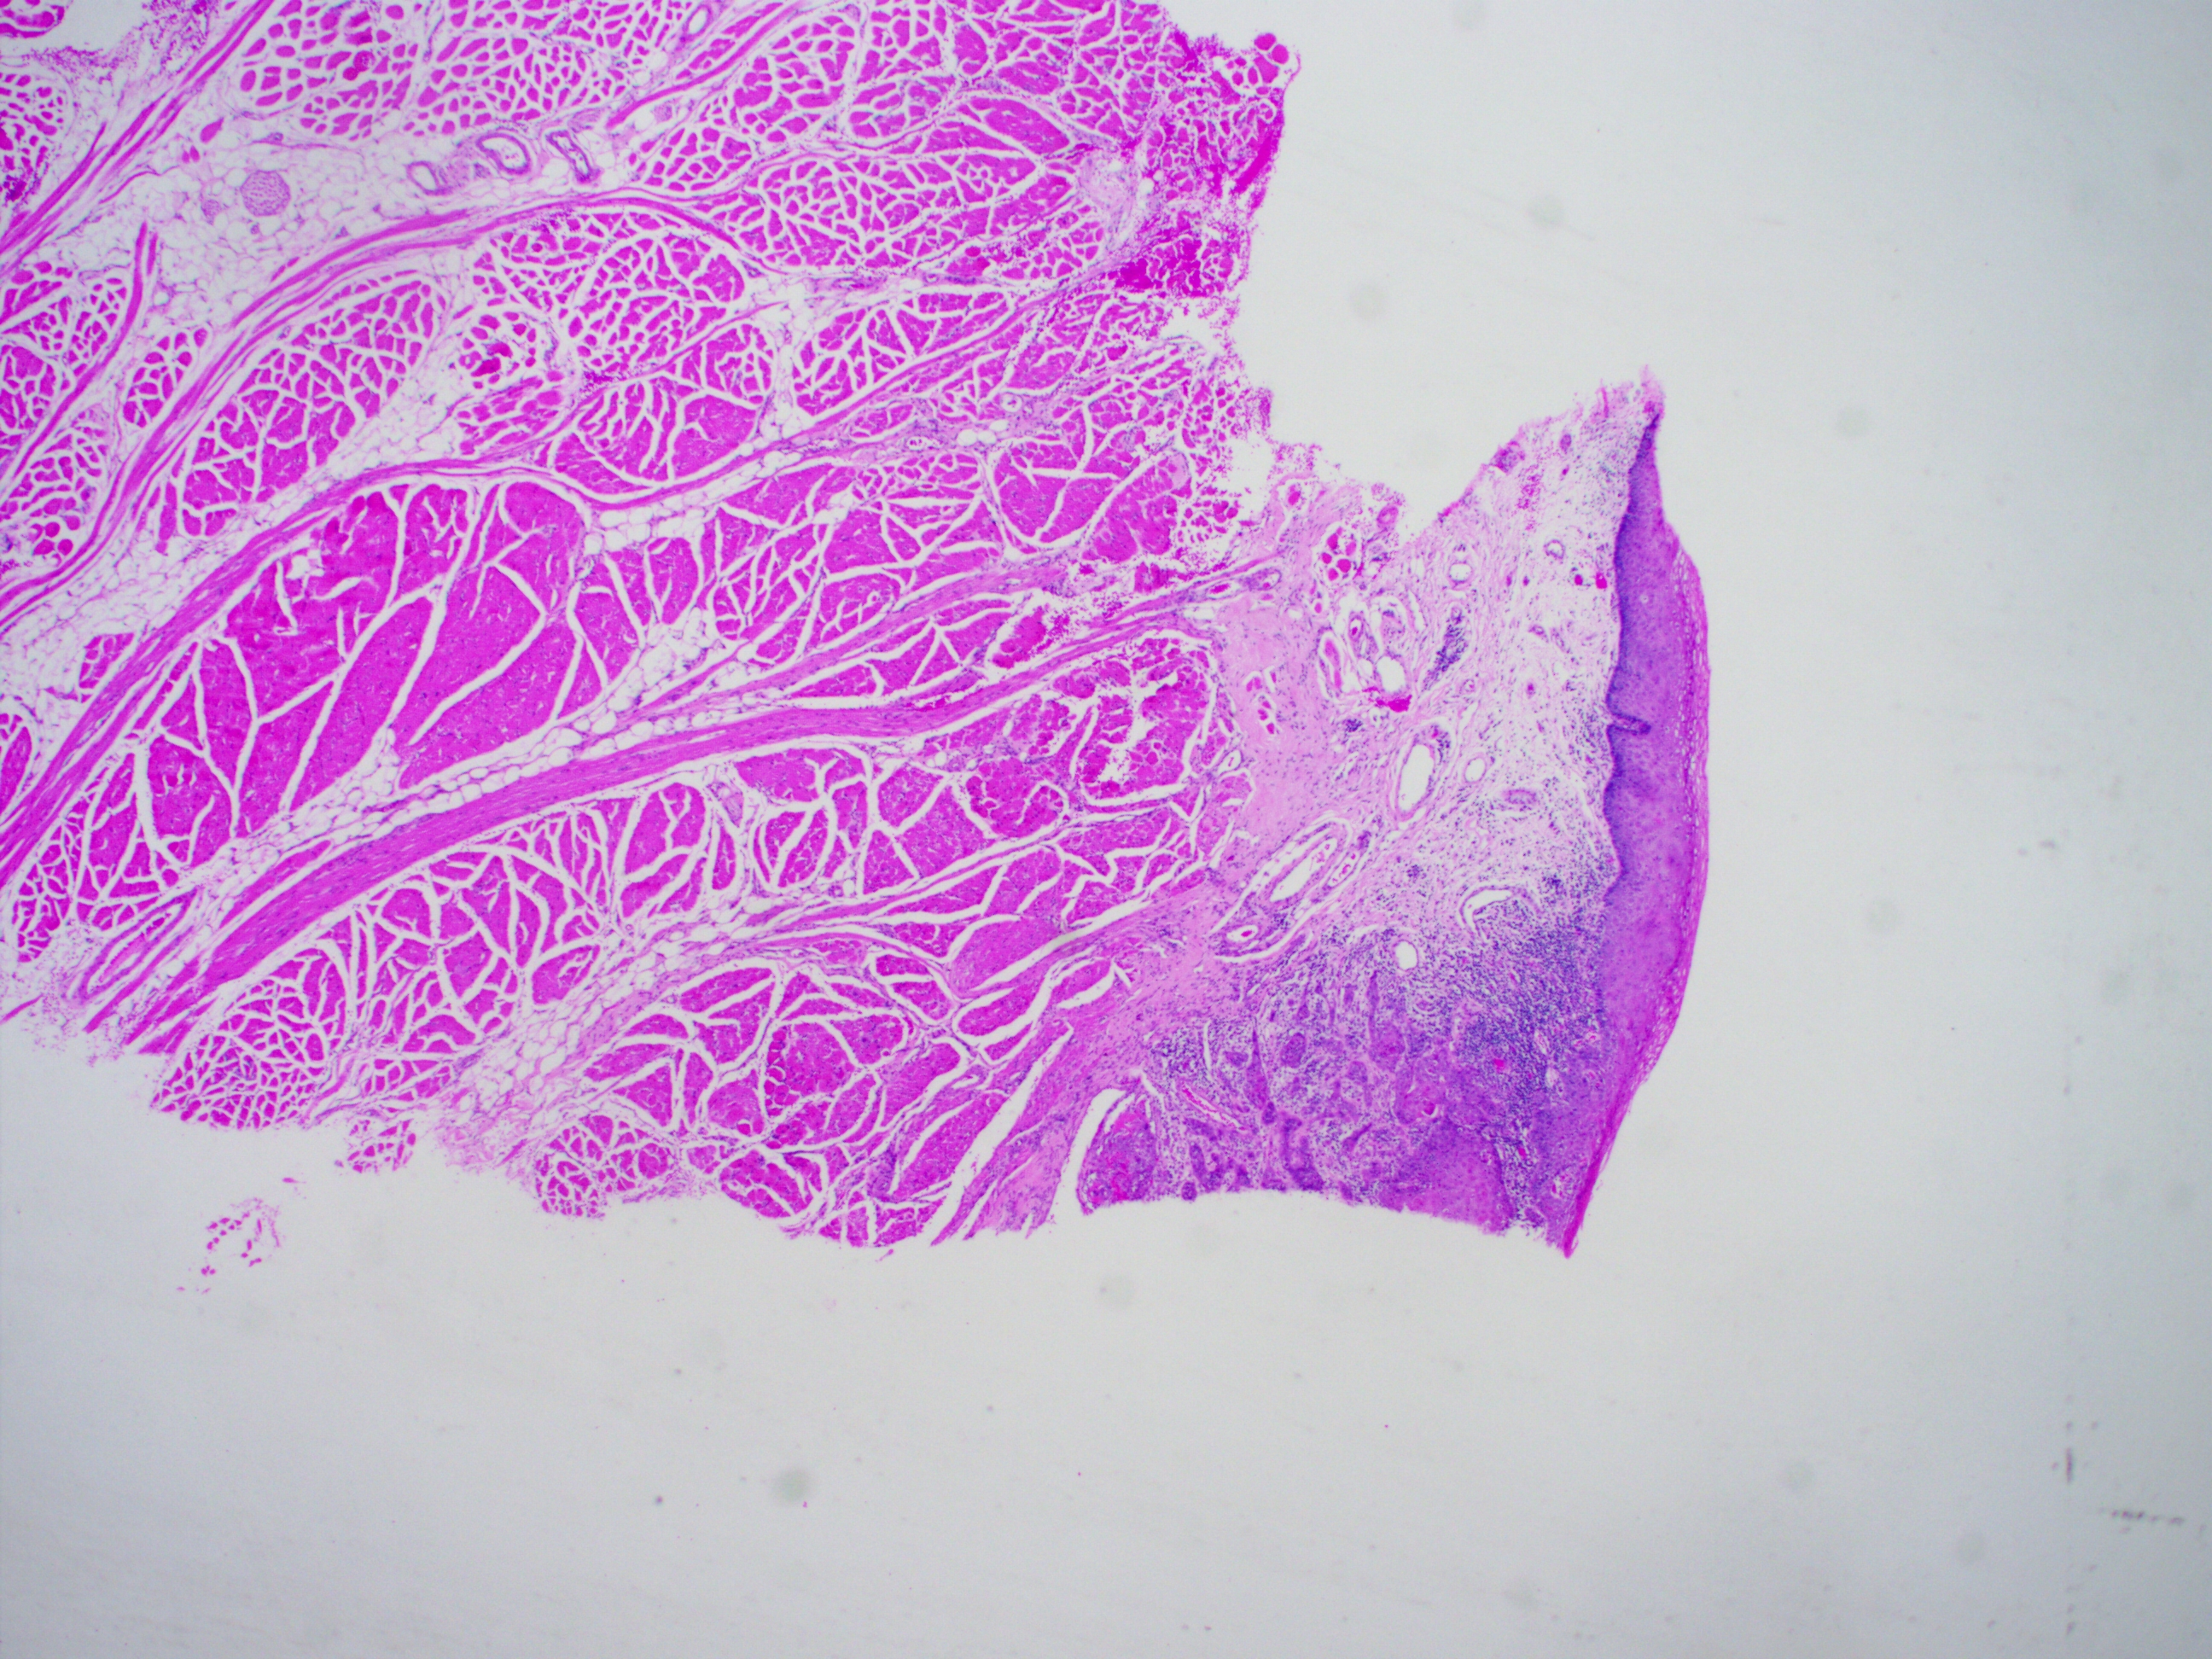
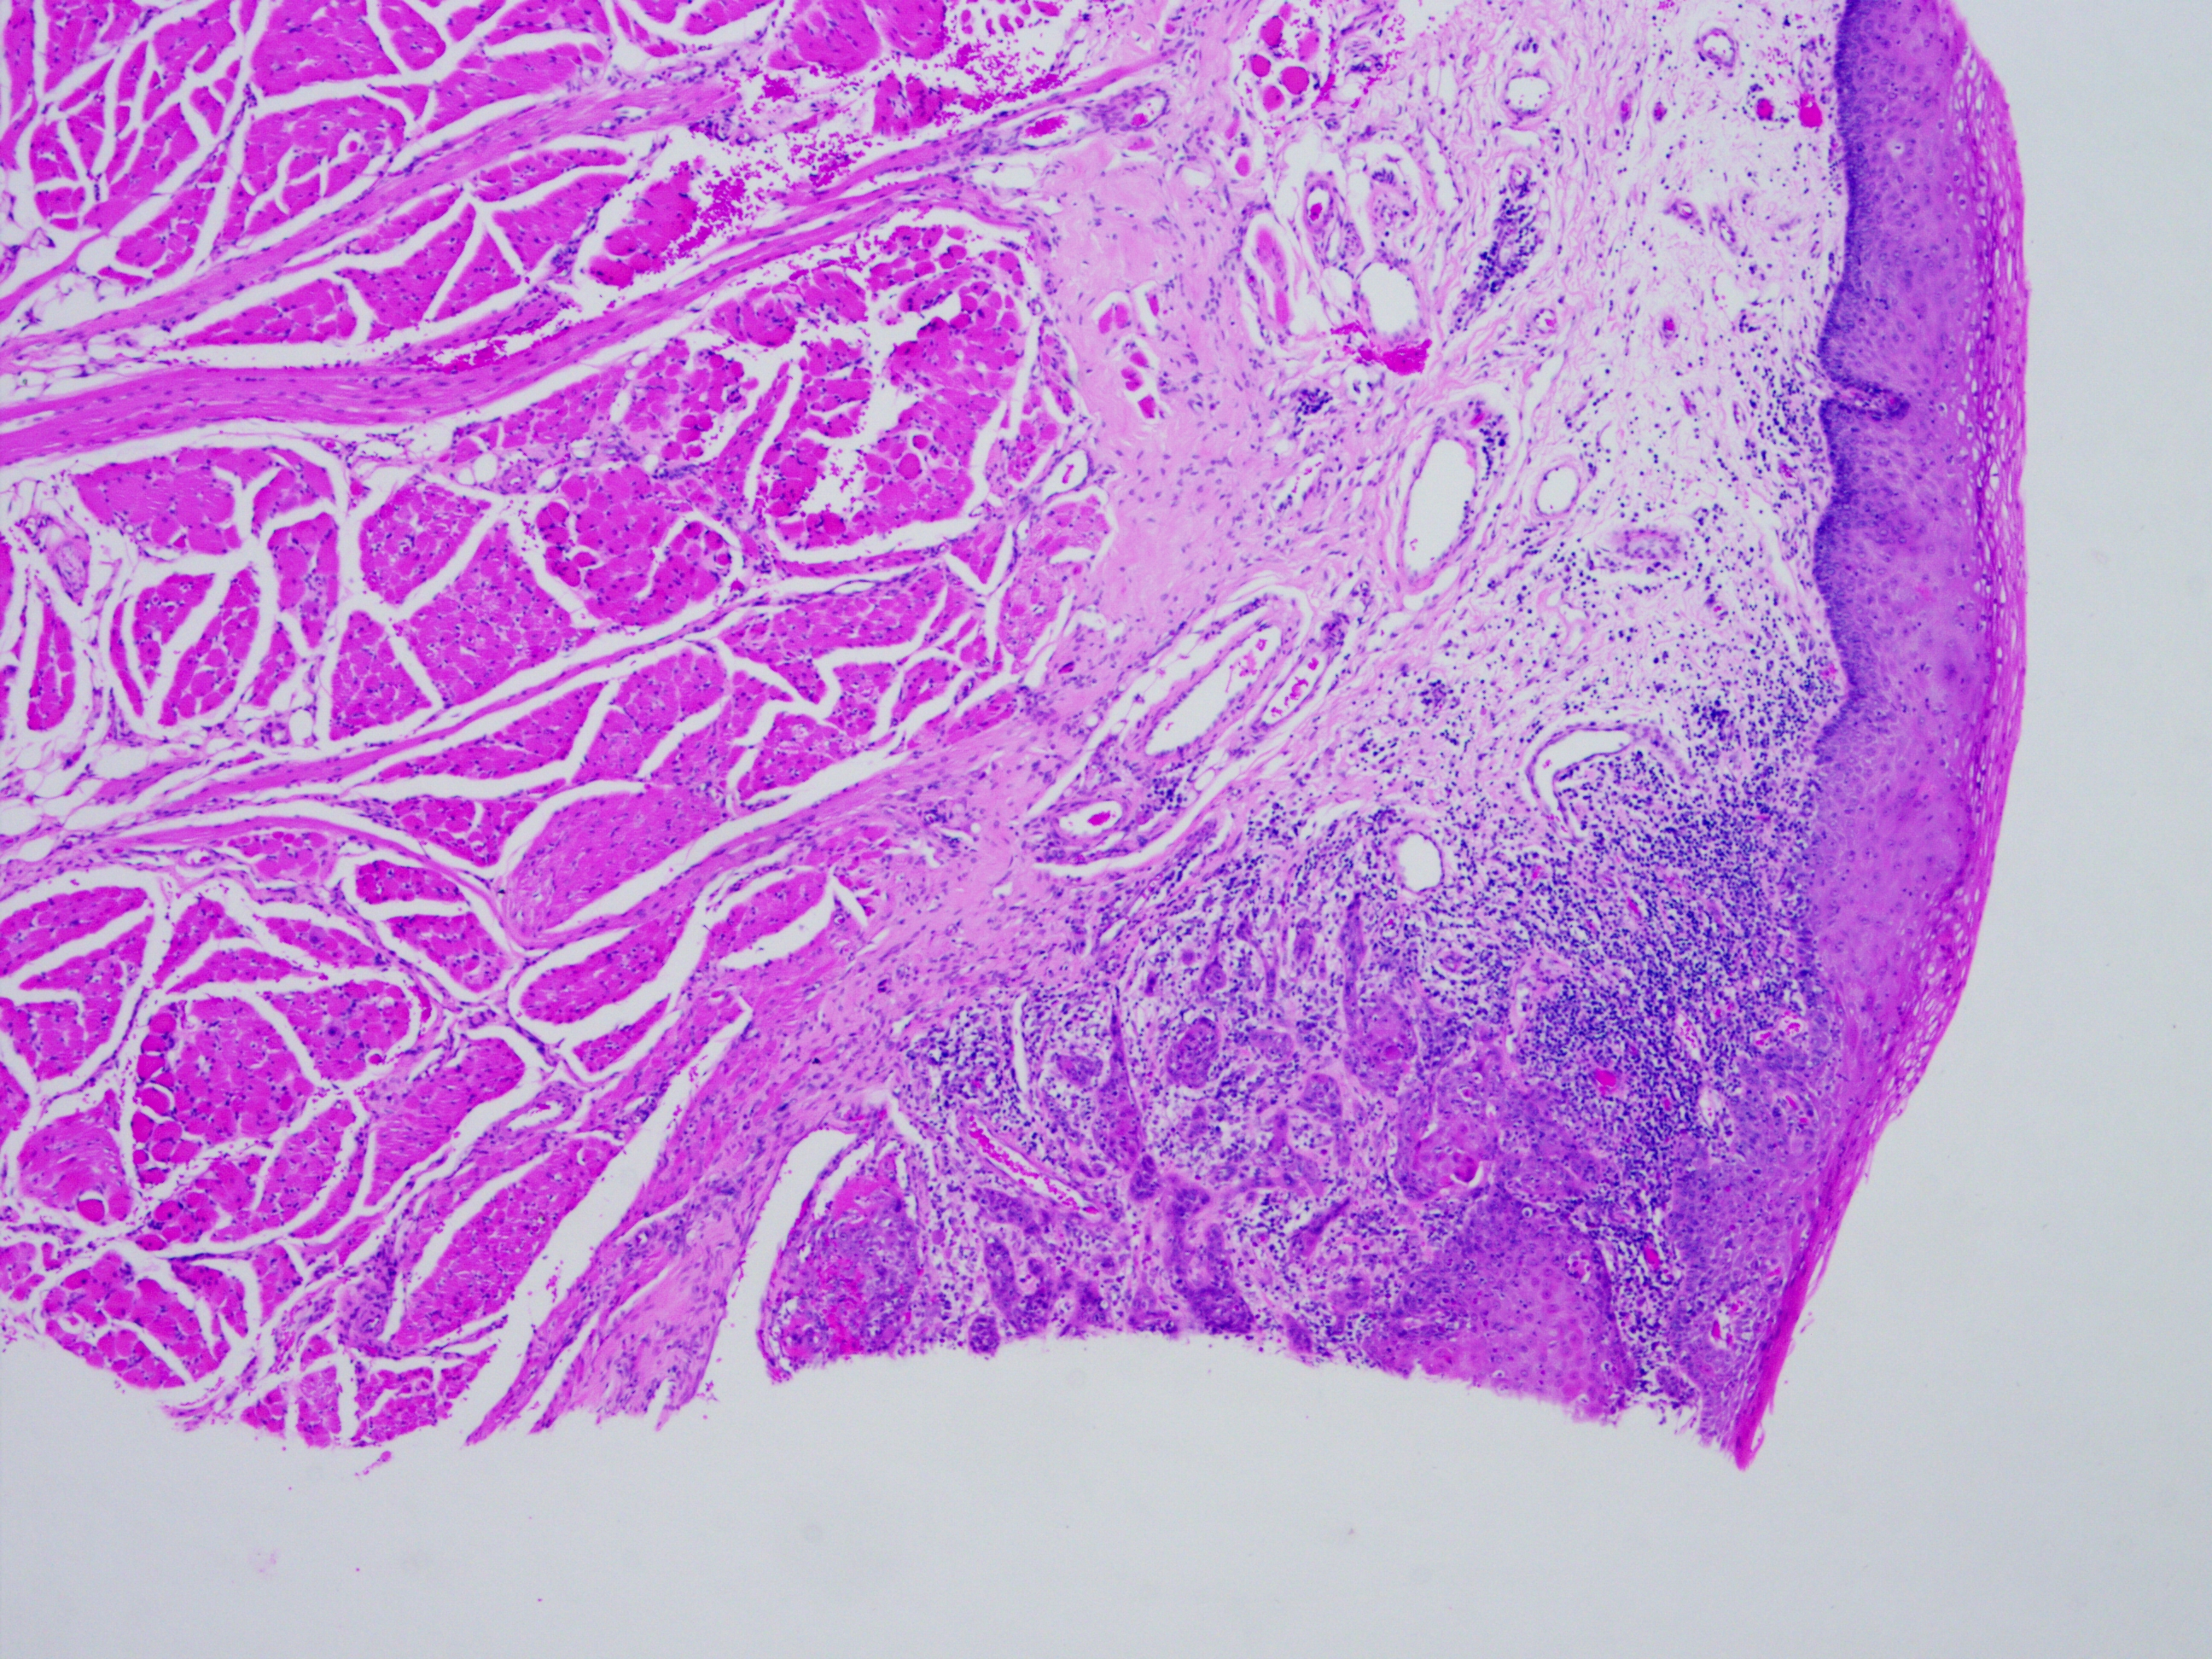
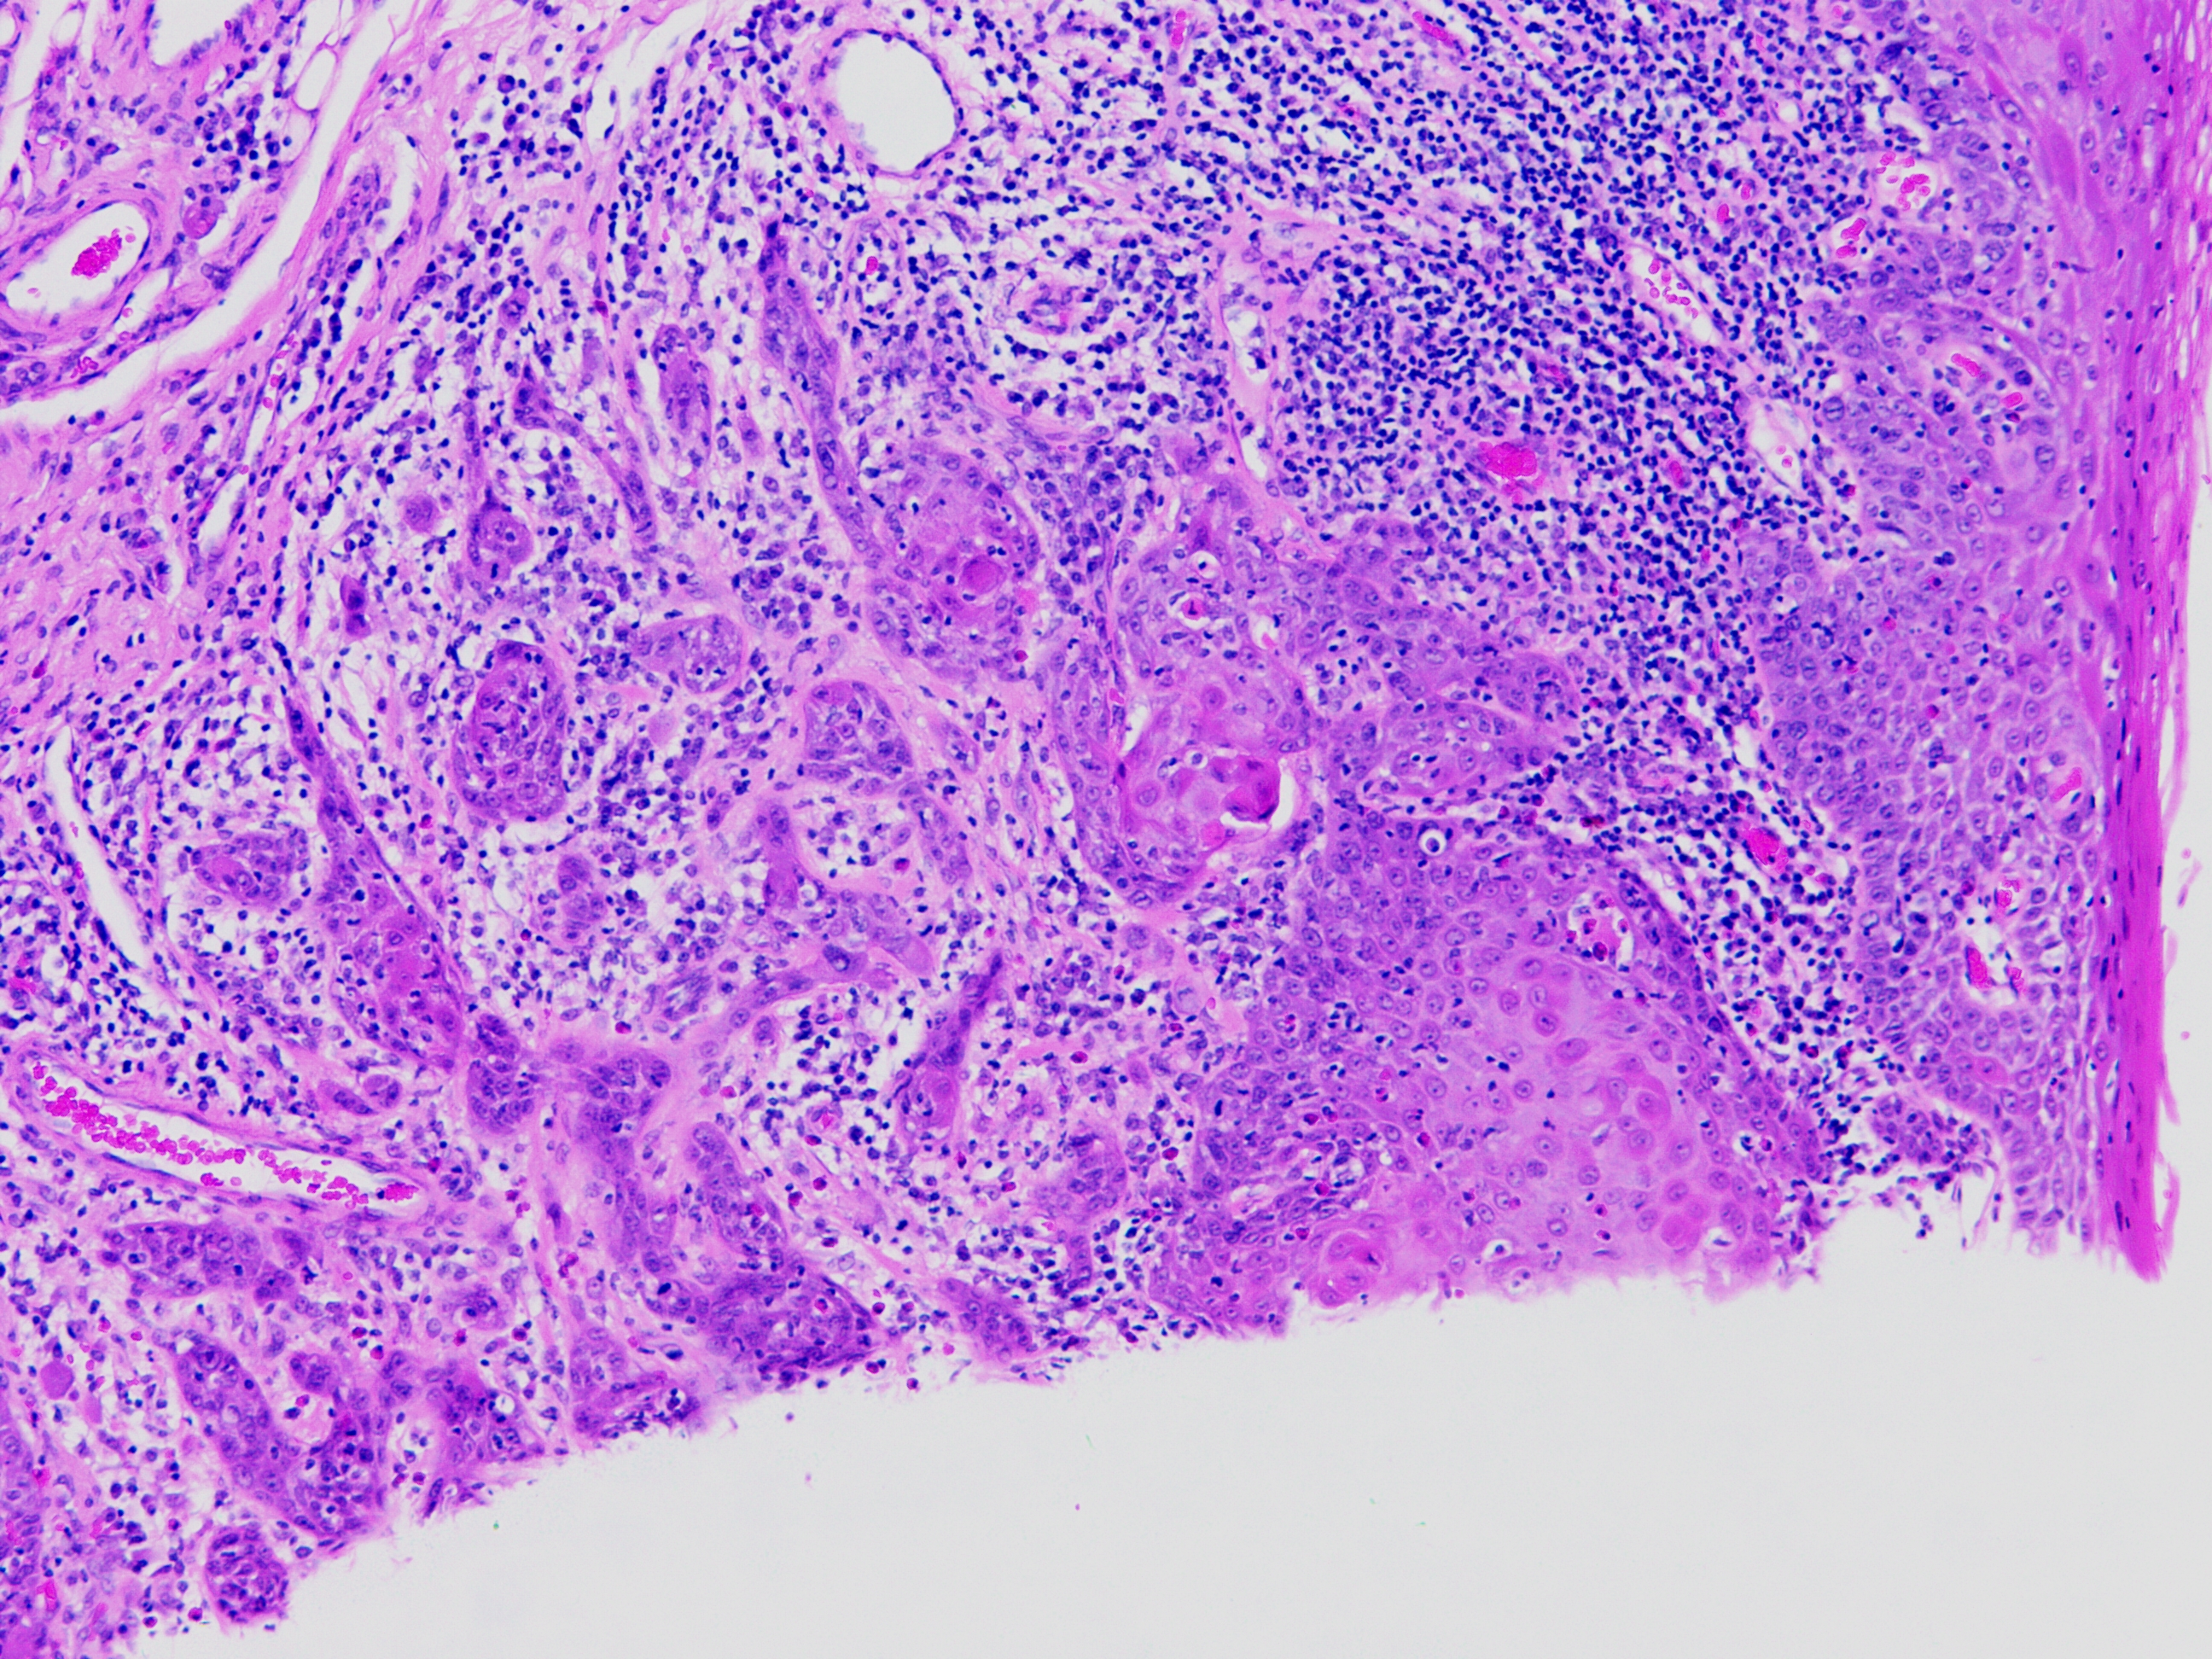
Three microscope photos at ×20, ×40 and ×100, in that order: a lesion removed from the tongue, stained with H&E, showing the lesion.
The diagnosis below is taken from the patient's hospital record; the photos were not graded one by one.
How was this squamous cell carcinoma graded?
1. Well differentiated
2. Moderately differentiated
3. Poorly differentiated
Well differentiated (option 1).